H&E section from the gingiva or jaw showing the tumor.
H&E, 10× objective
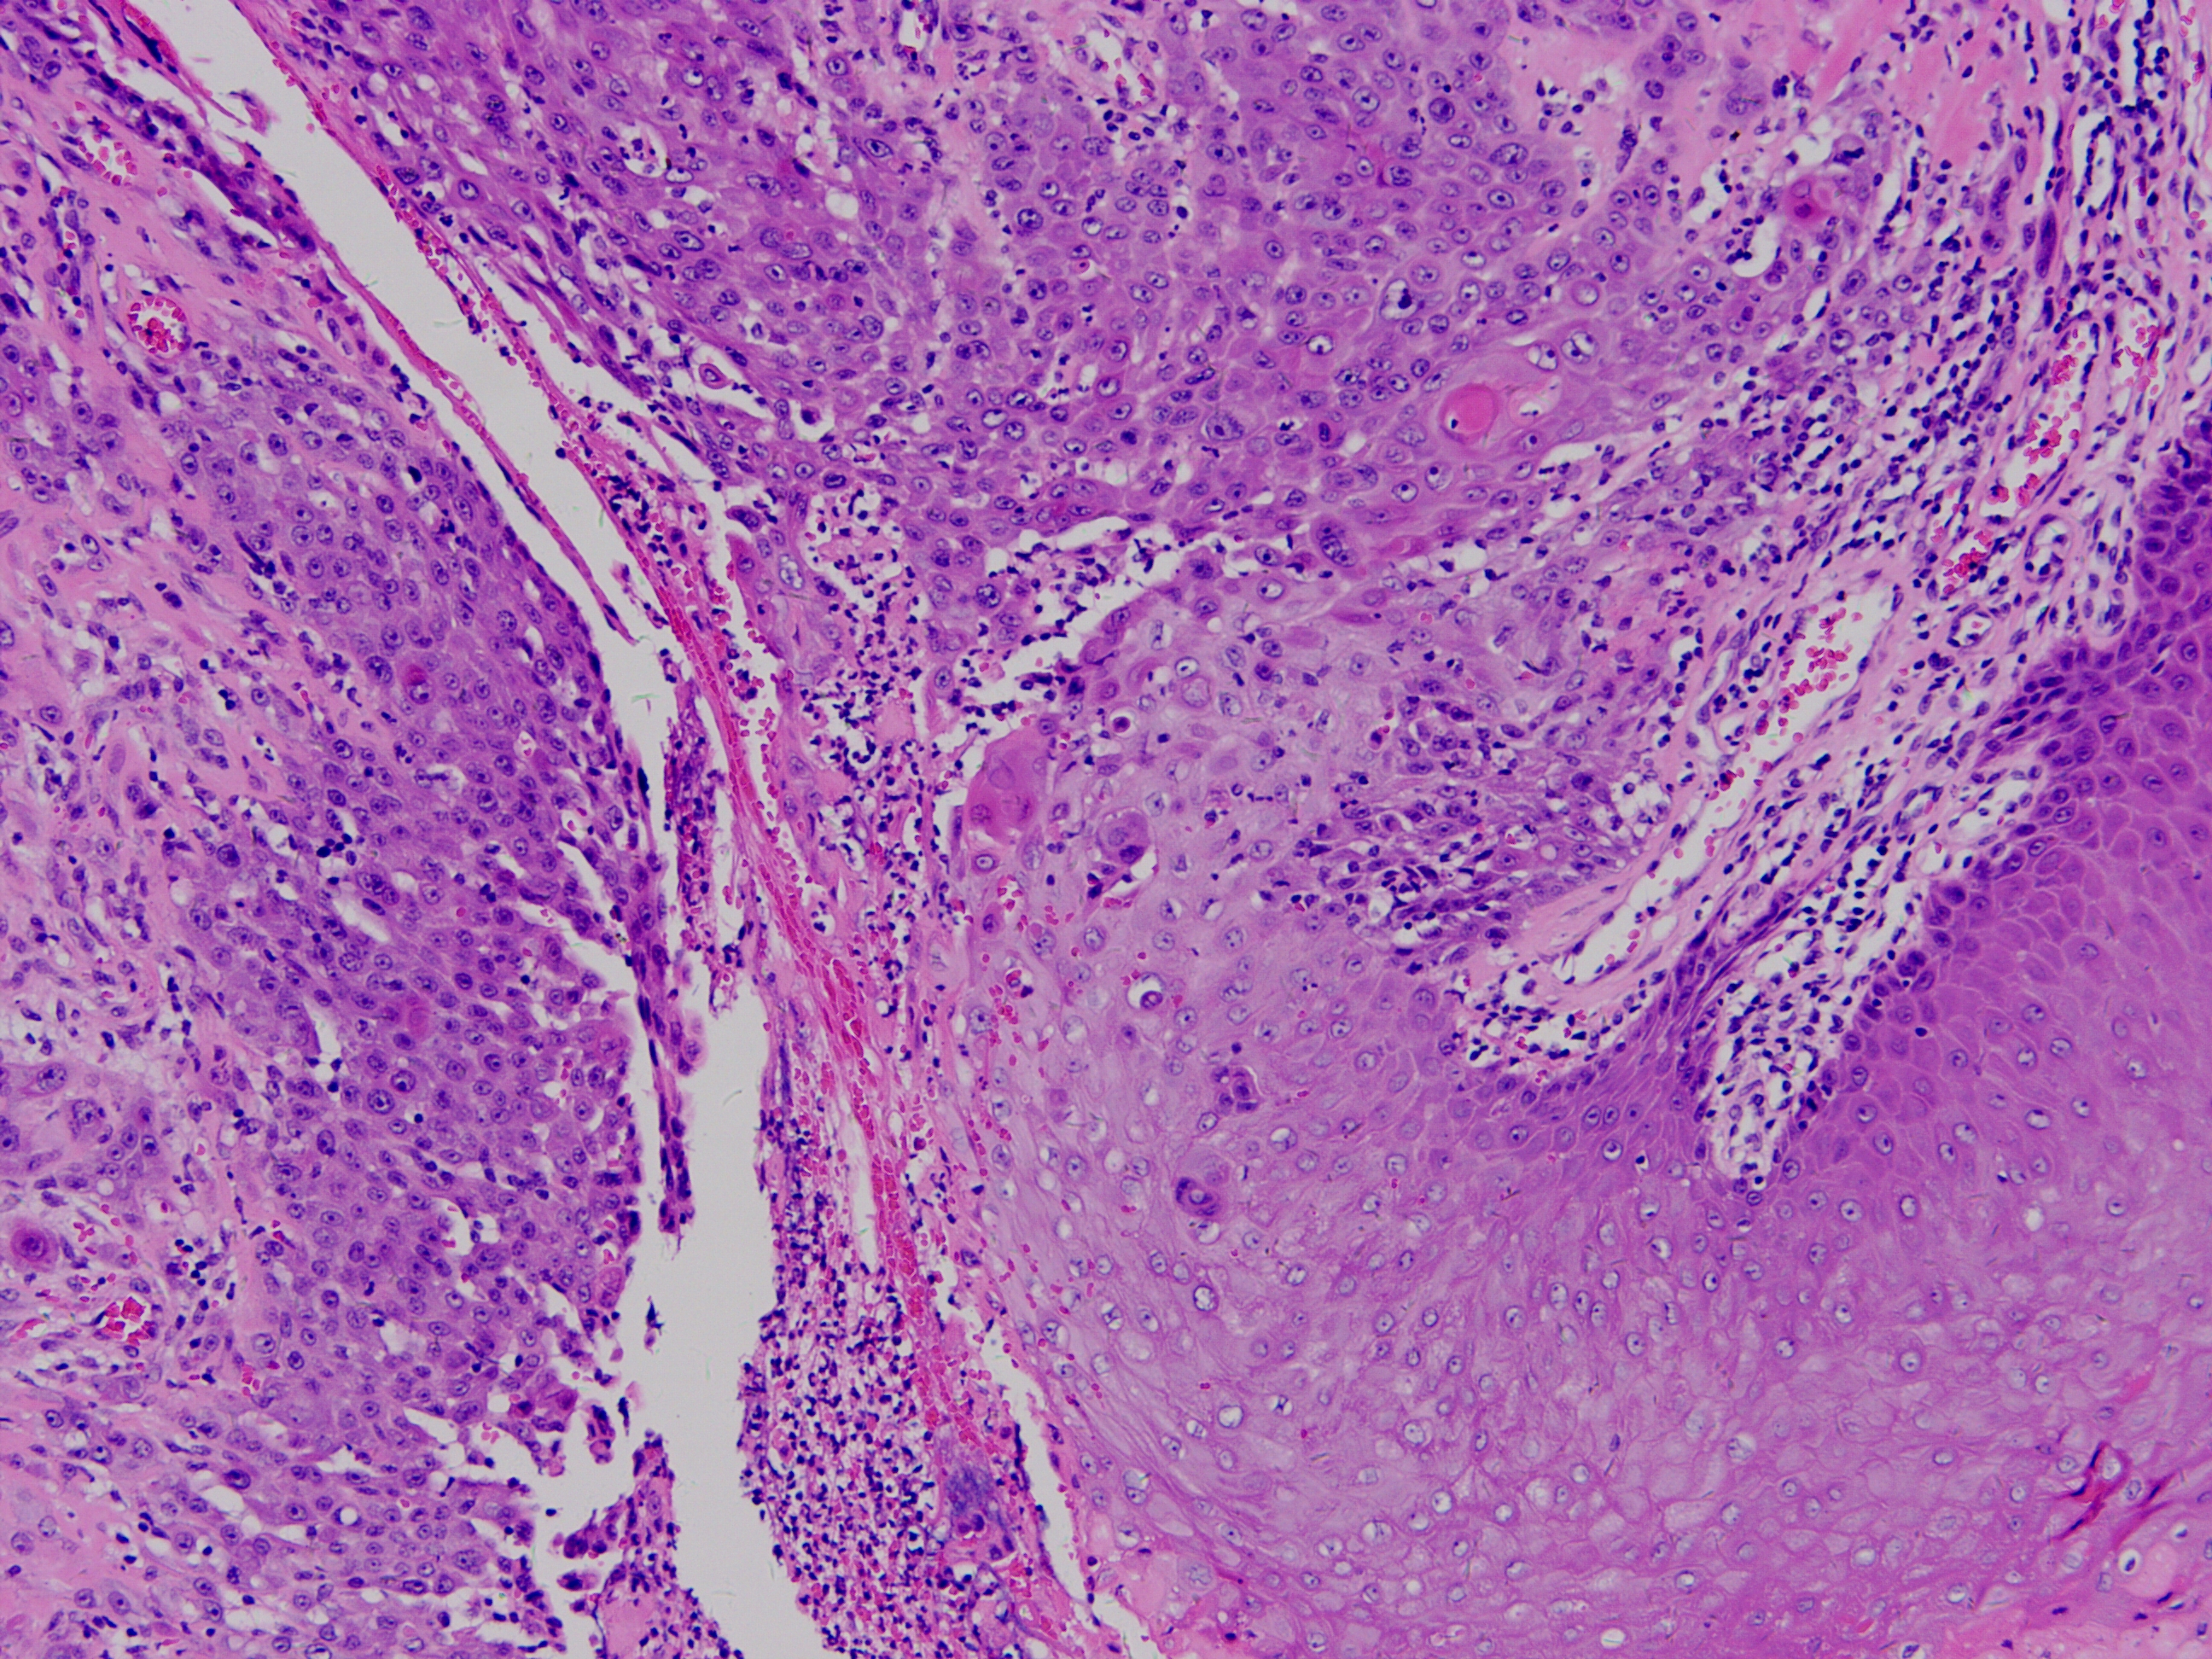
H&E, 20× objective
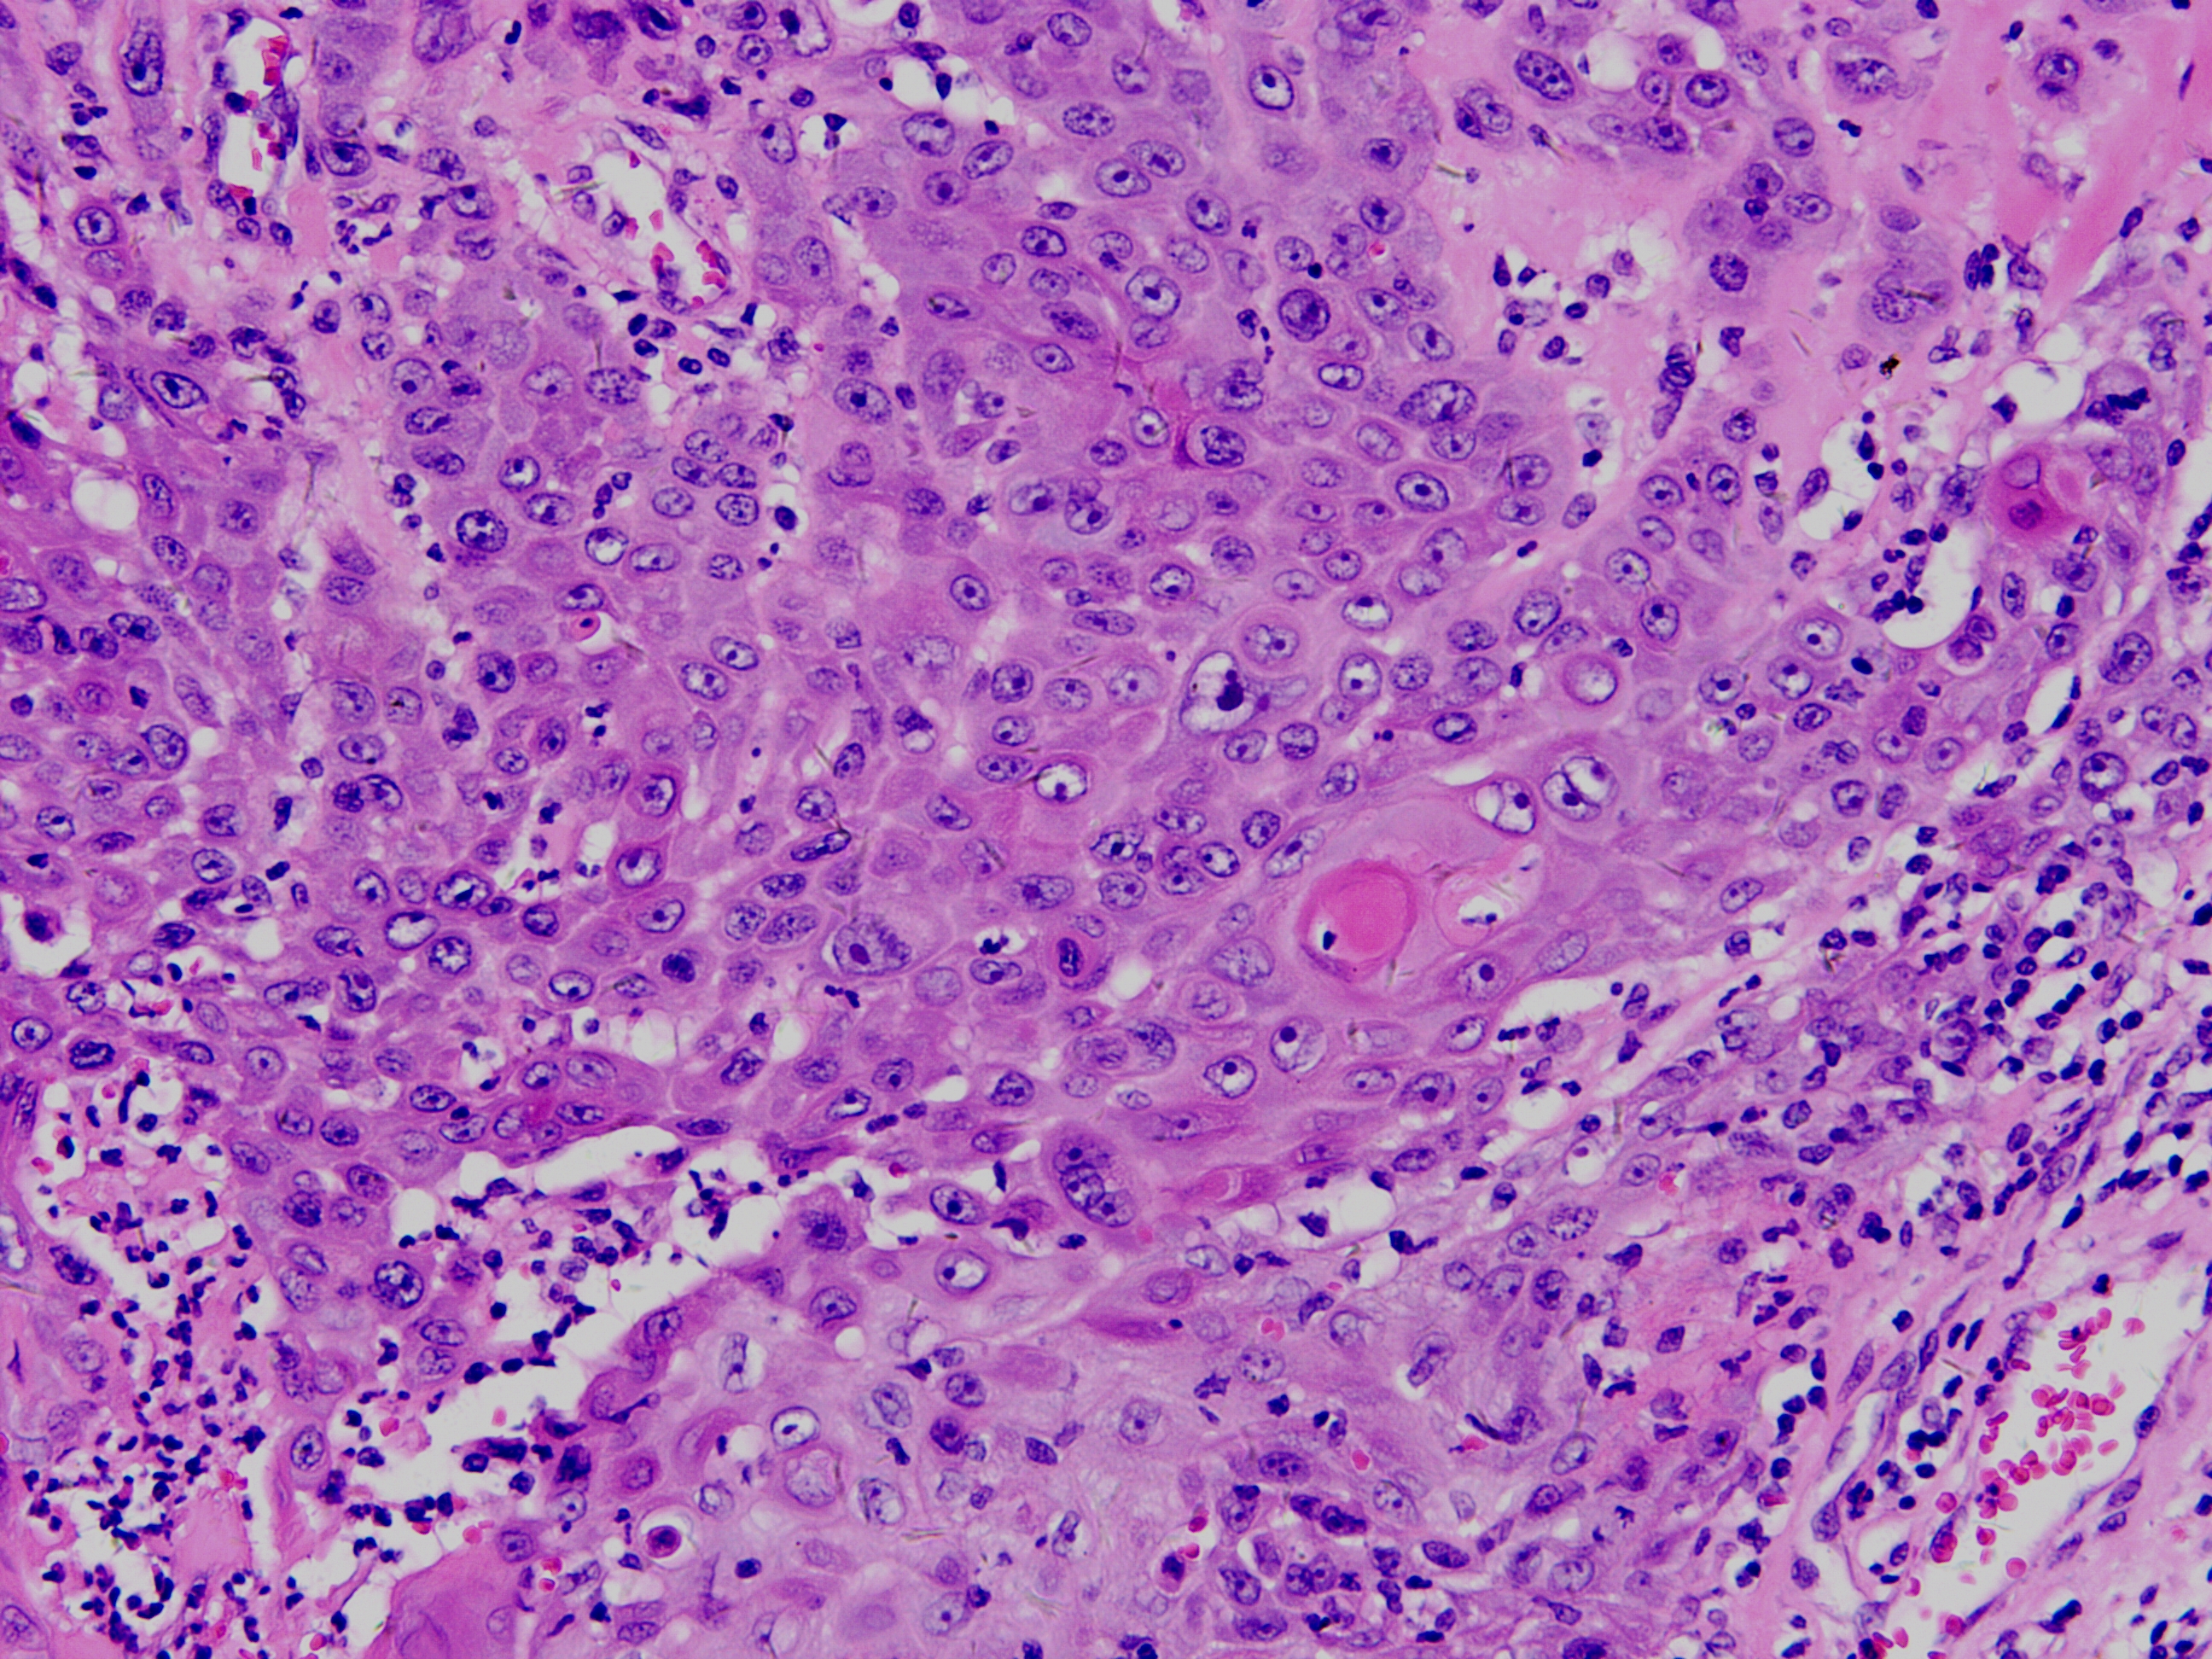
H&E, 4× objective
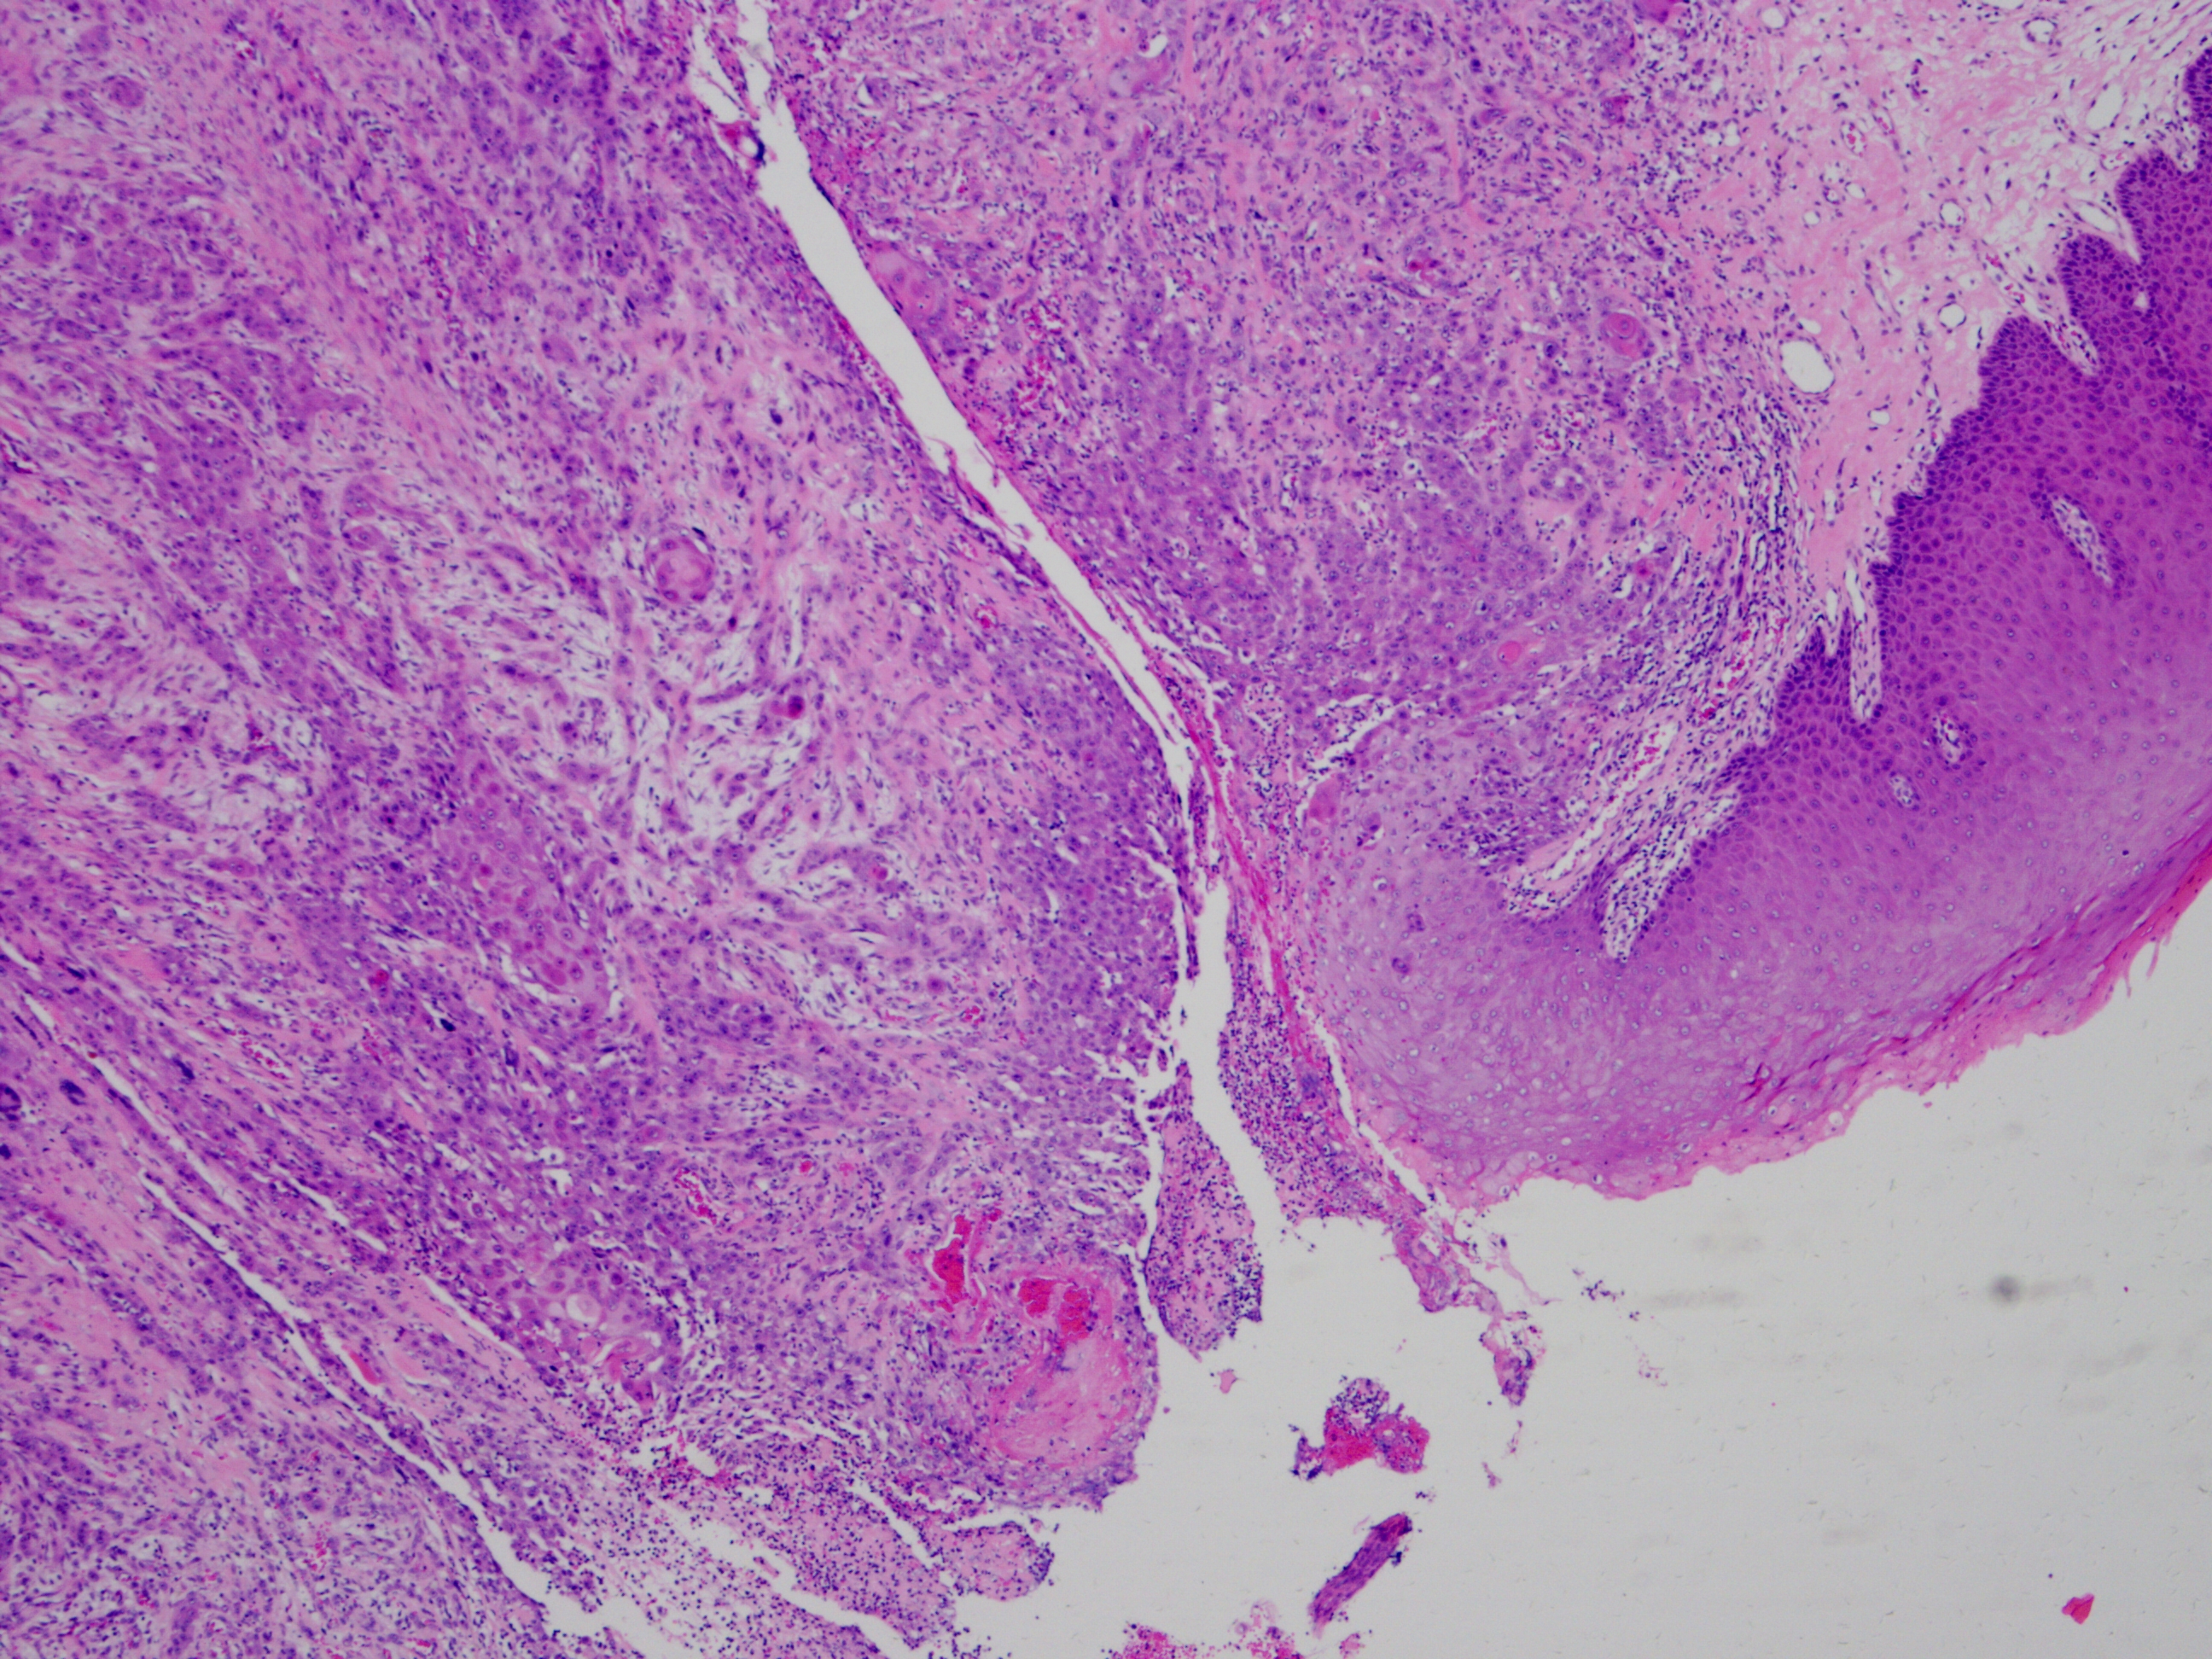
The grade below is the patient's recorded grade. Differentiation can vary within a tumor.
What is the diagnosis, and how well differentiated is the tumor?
Squamous cell carcinoma (SCC), moderately differentiated.